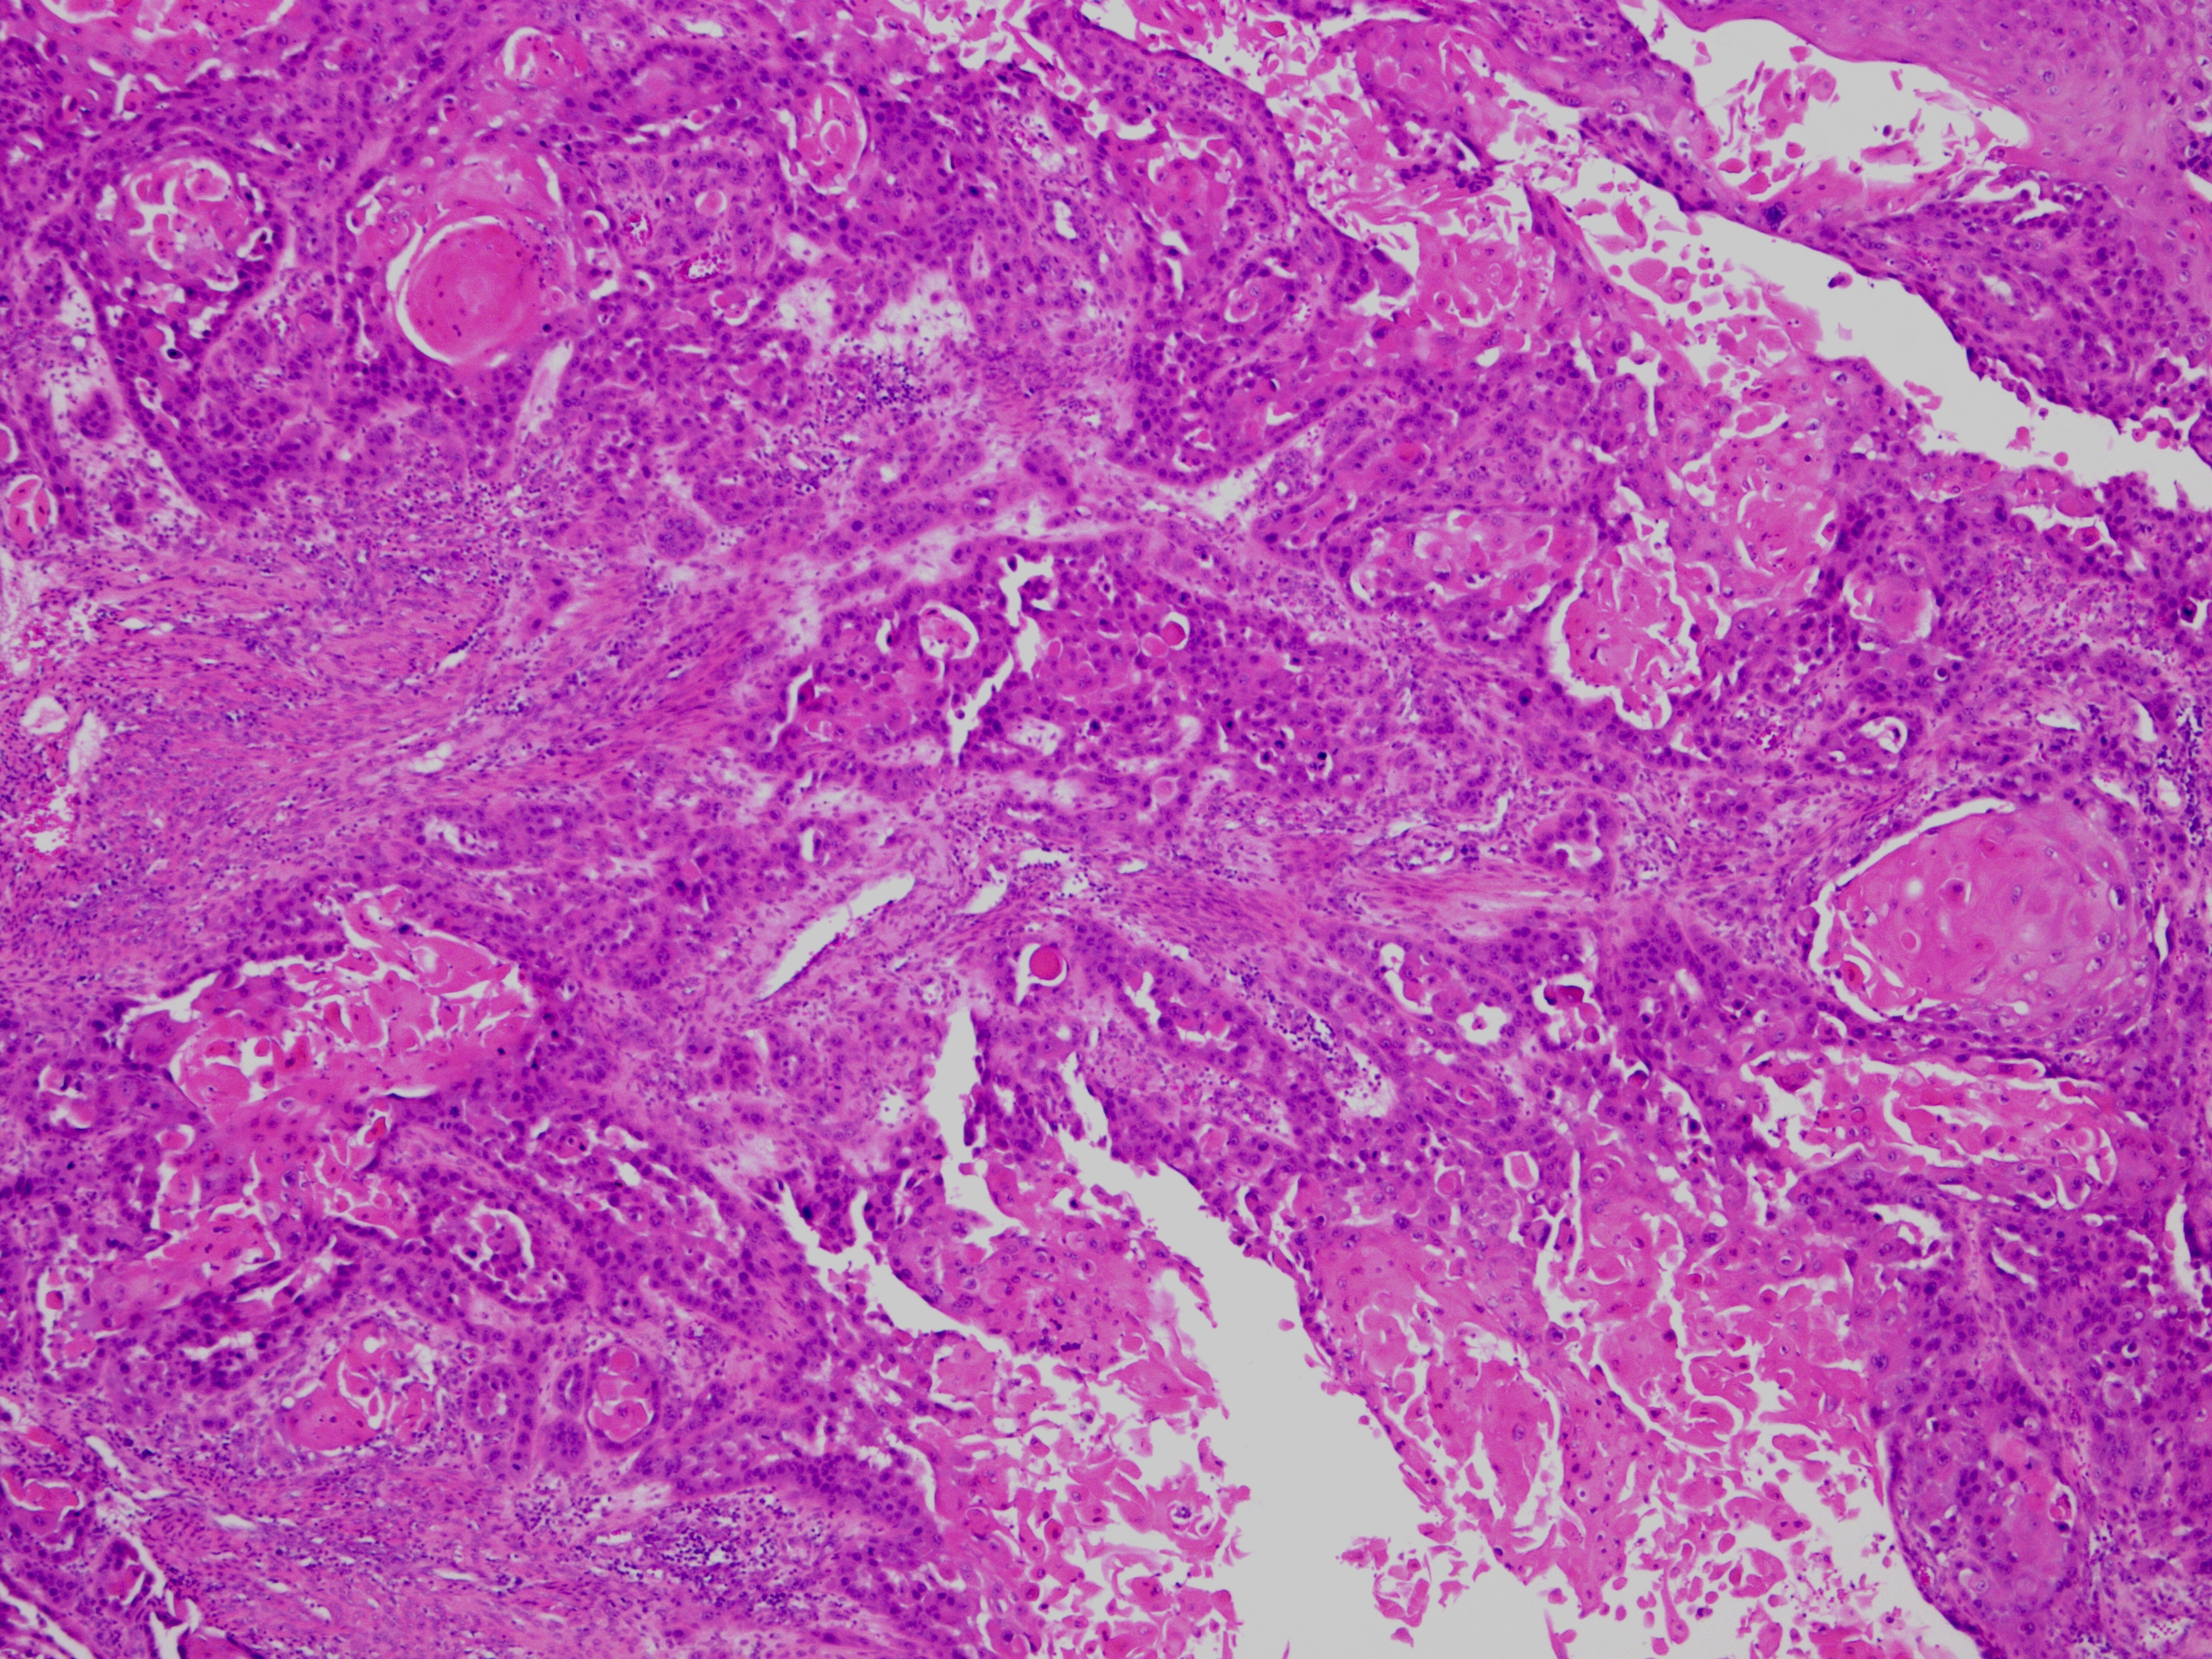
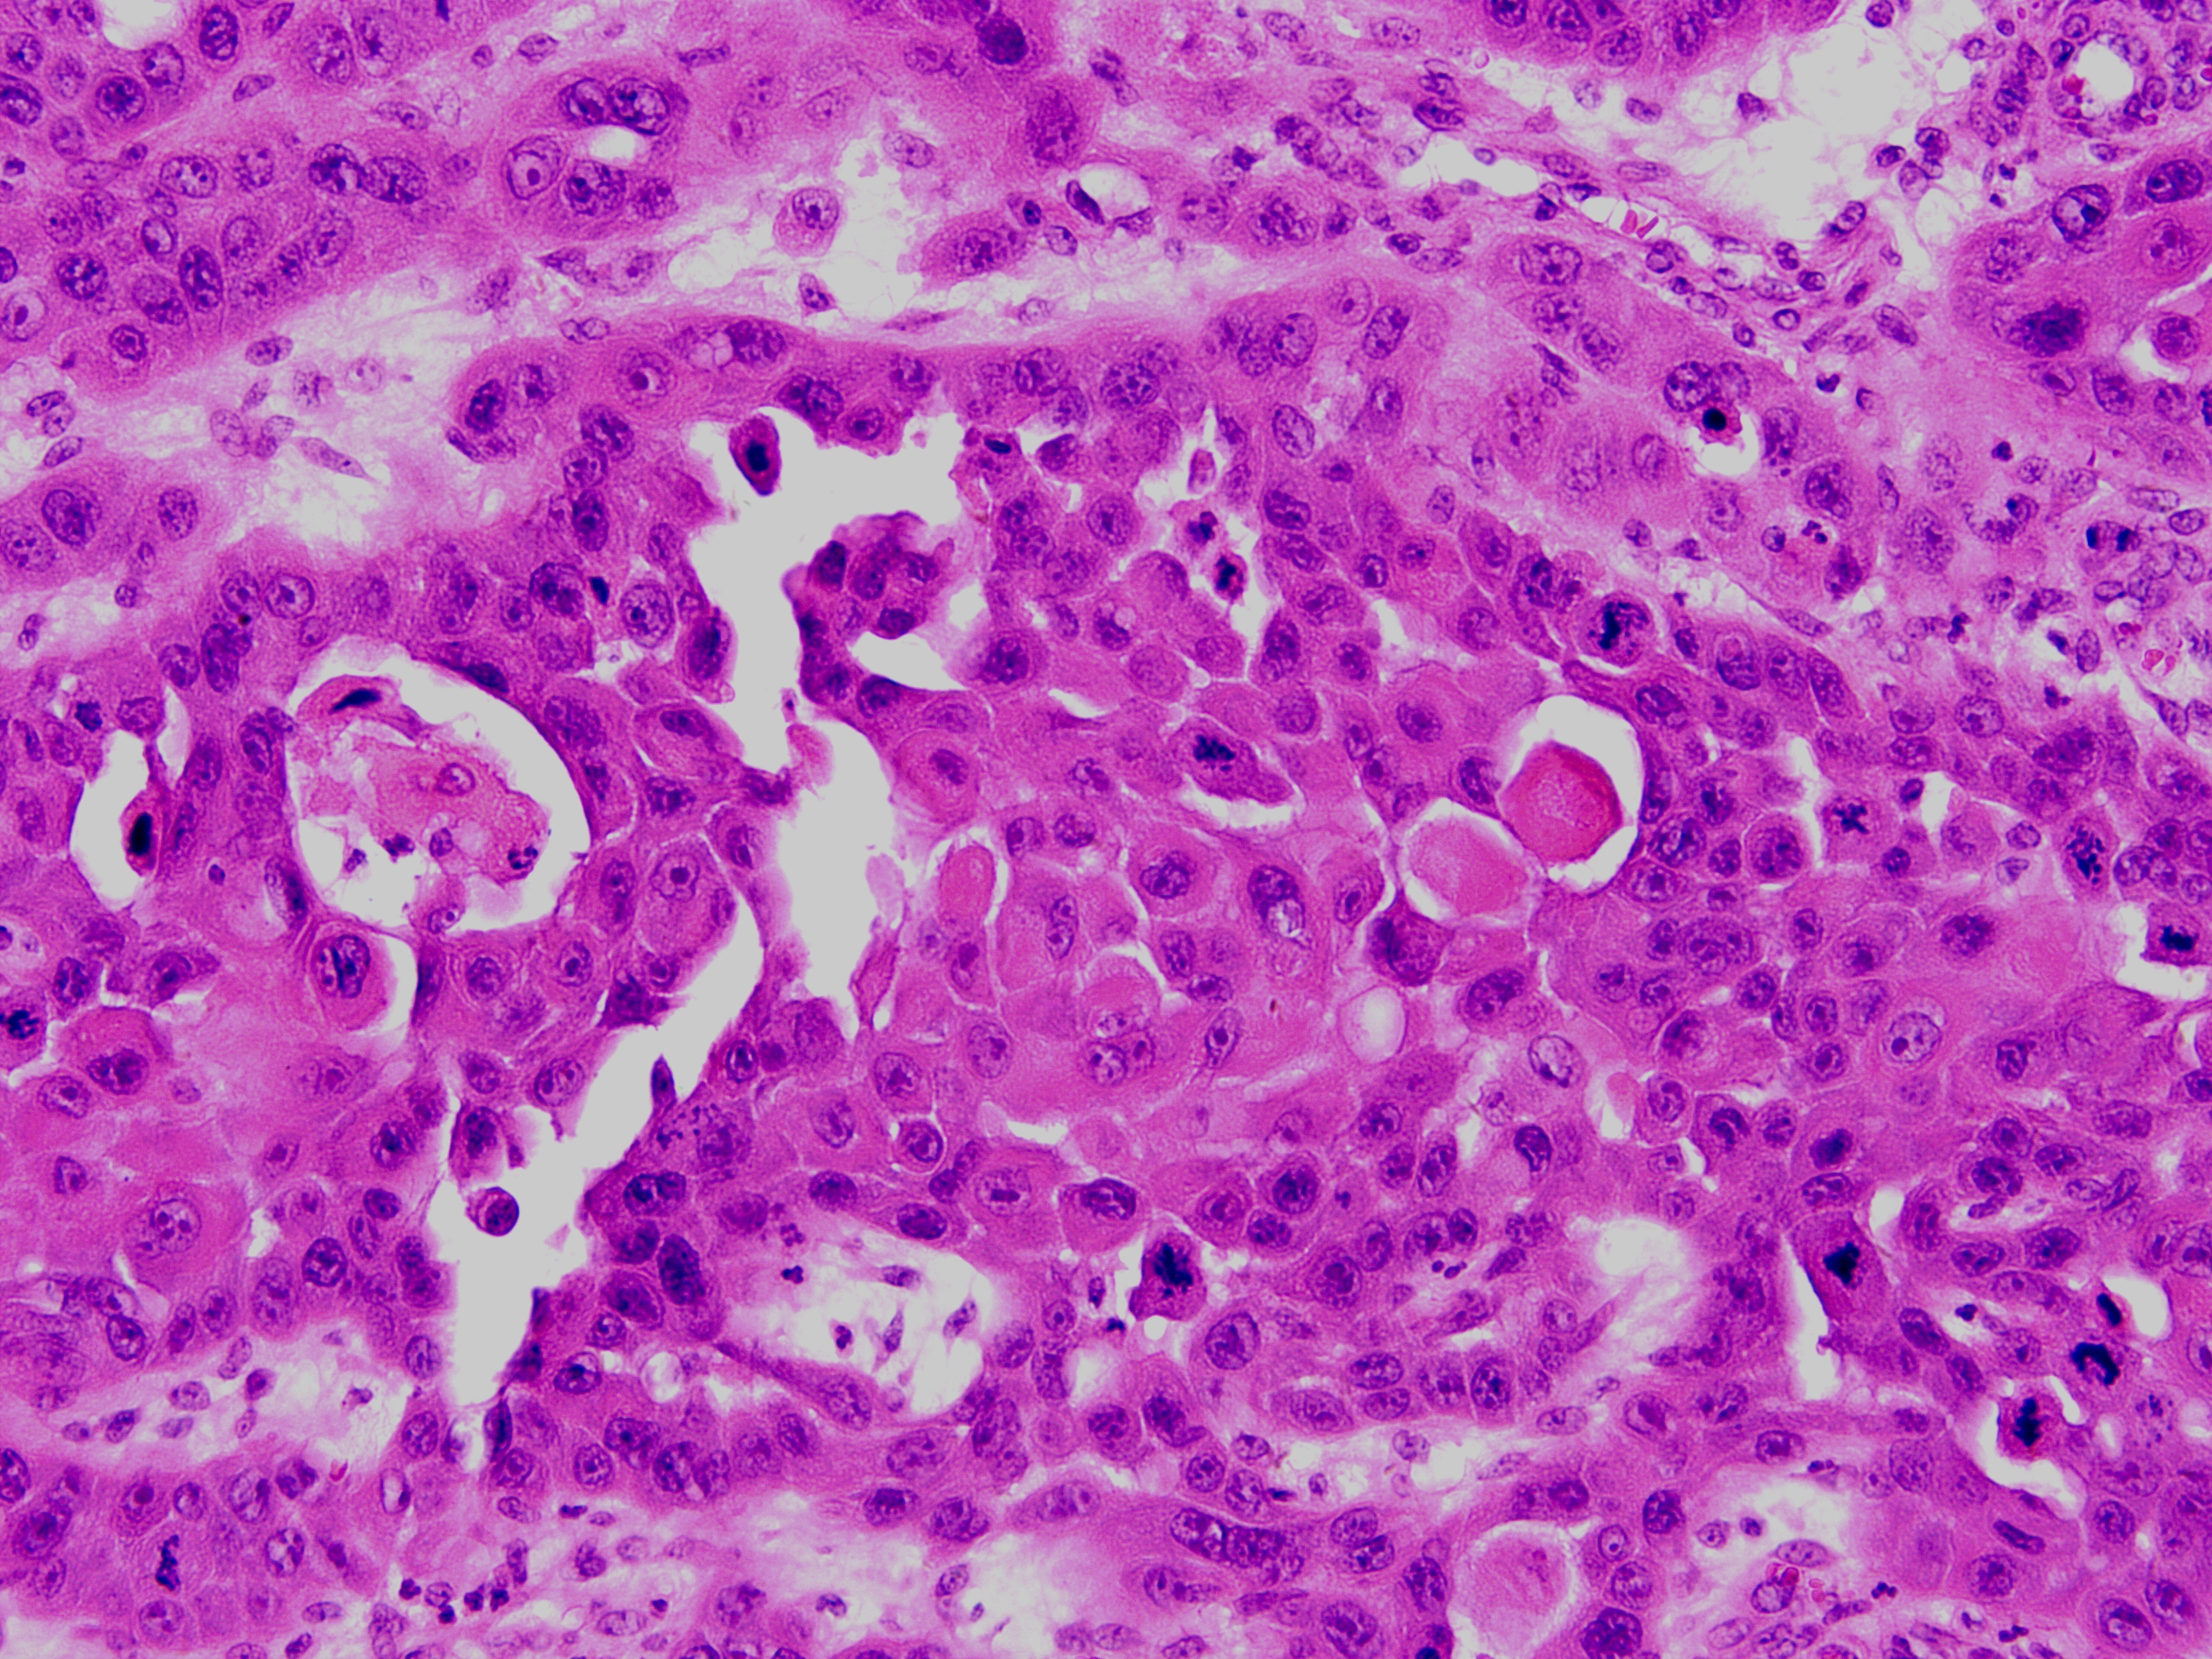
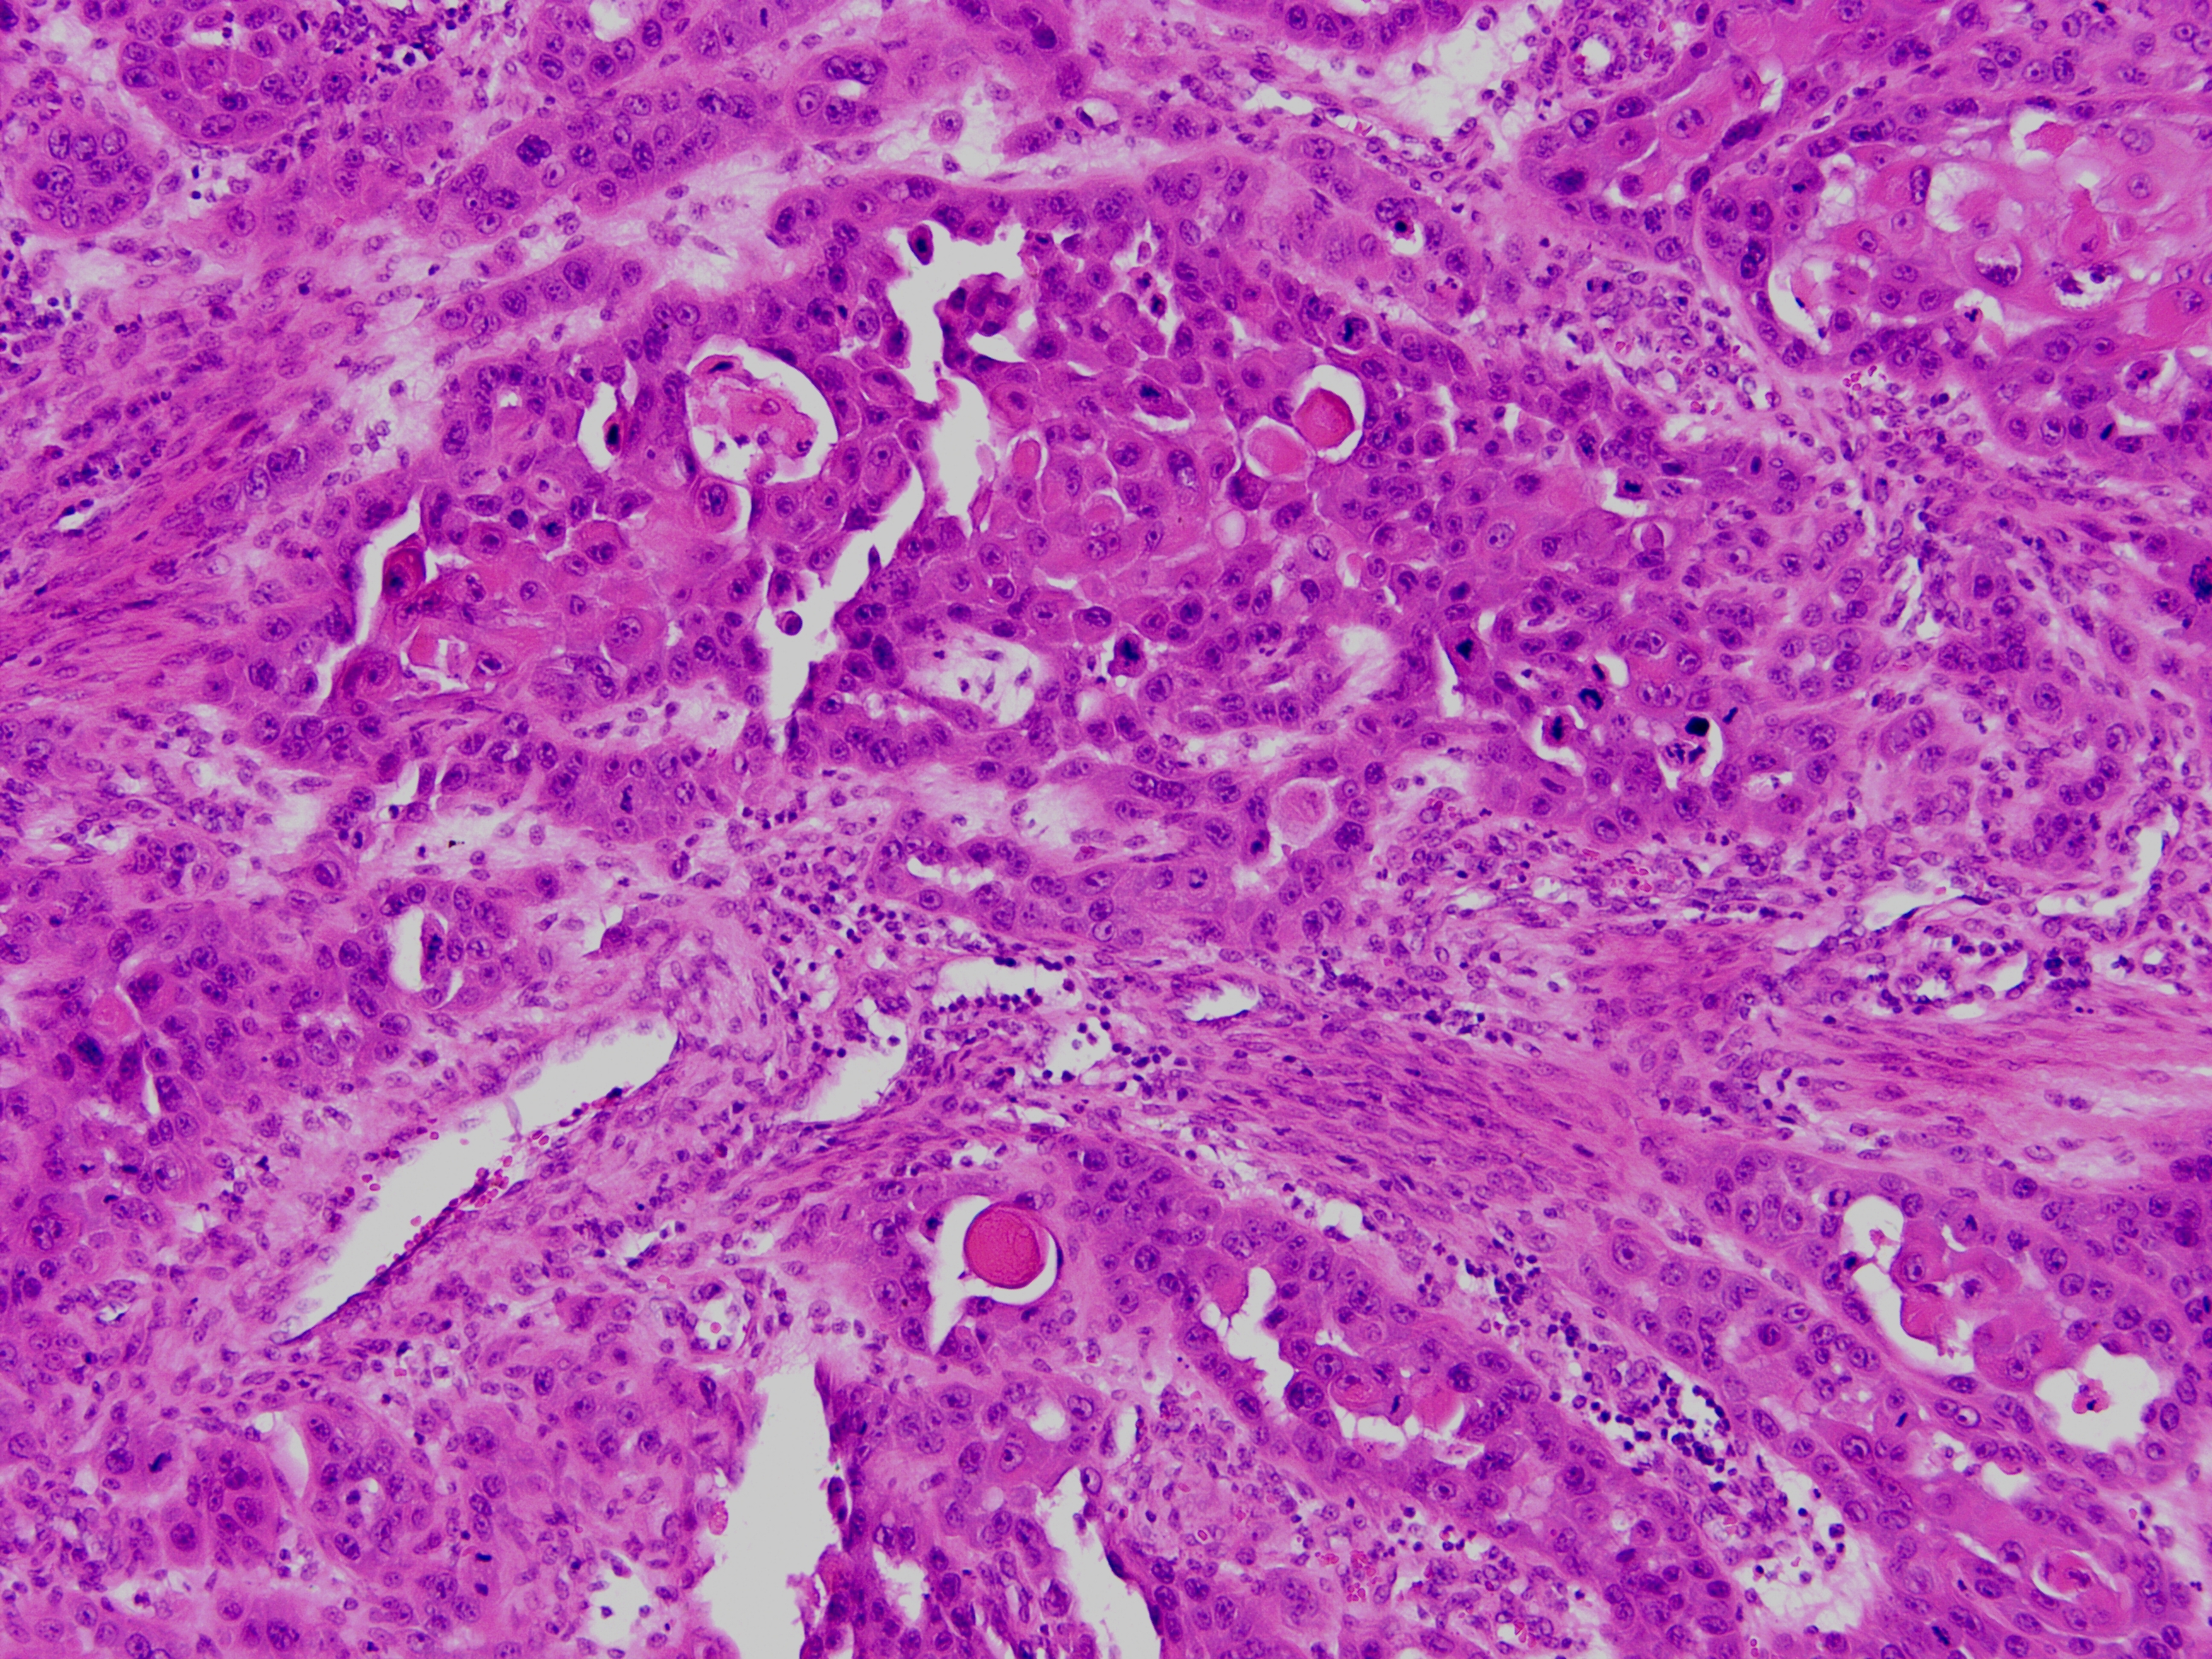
Formalin-fixed, paraffin-embedded tissue from the gingiva or jaw, stained with H&E; three microscope photos from the core of the tumor at ×40, ×200 and ×100, in that order.
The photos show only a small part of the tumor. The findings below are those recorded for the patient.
The patient's tumor was reported as oral squamous cell carcinoma, moderately differentiated. There is no record of perineural invasion, vascular invasion or regional lymph node metastasis. The resection margin was recorded as negative.